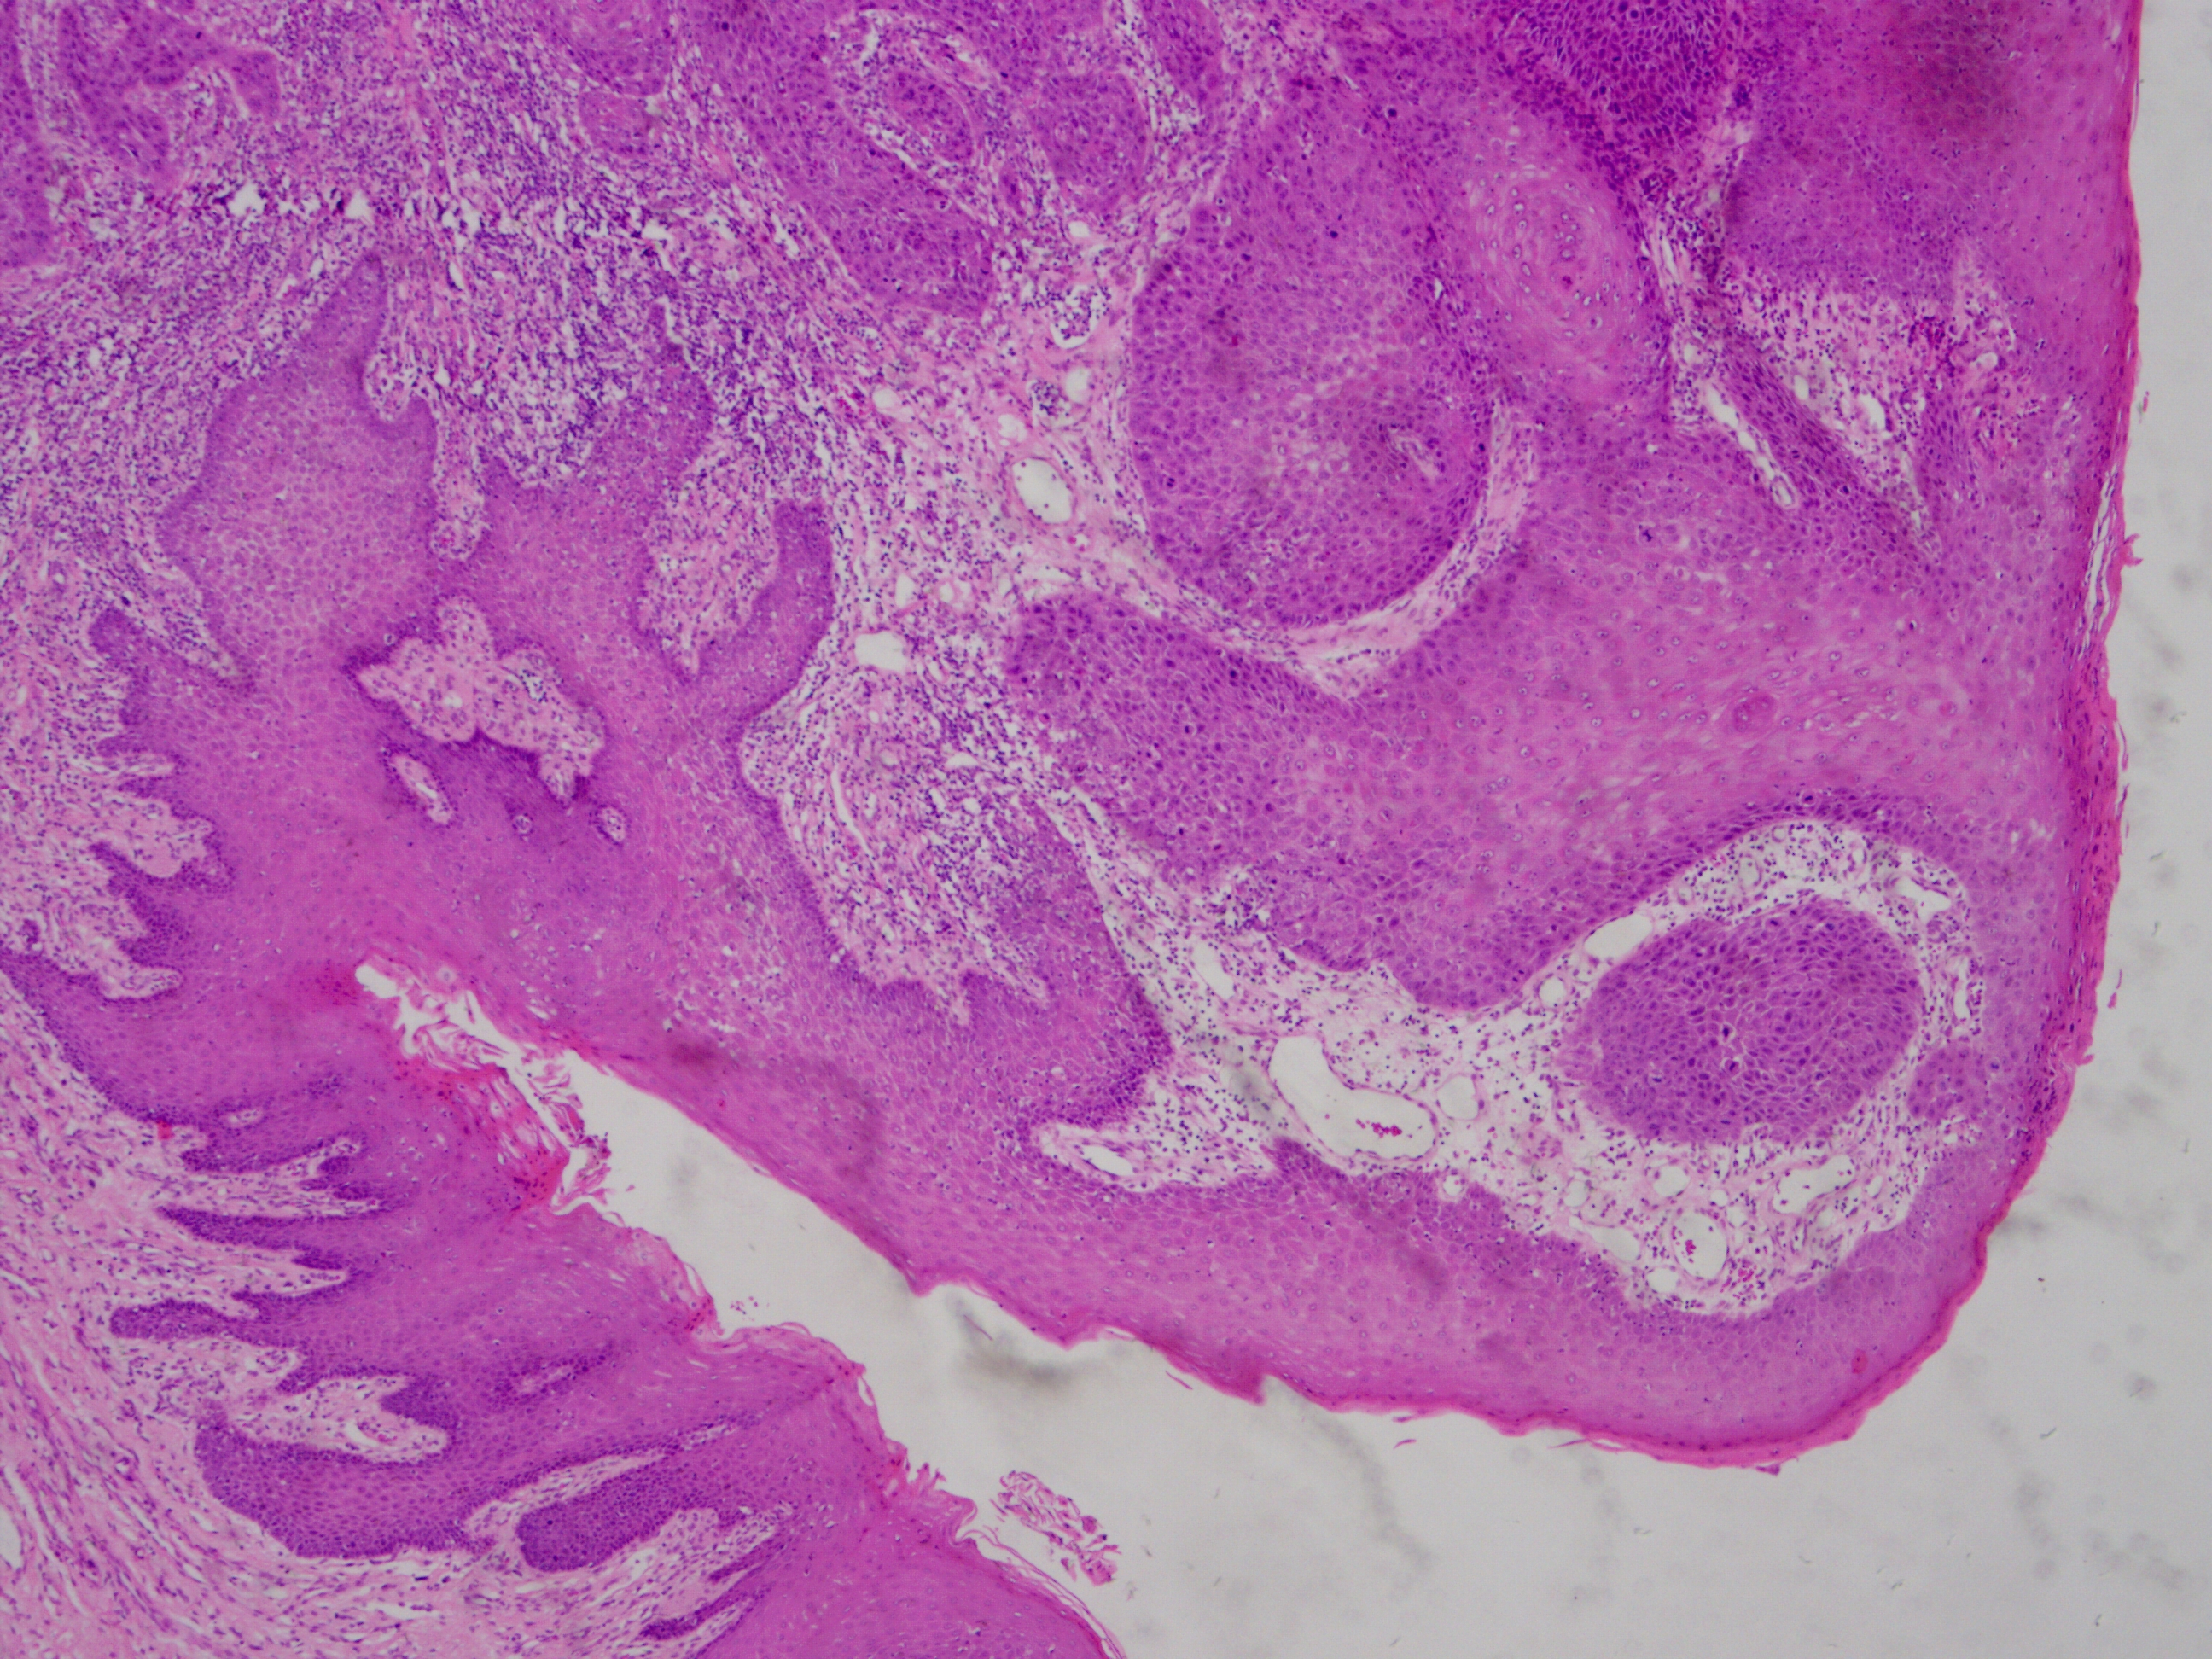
Figure 1. H&E, 4x objective.
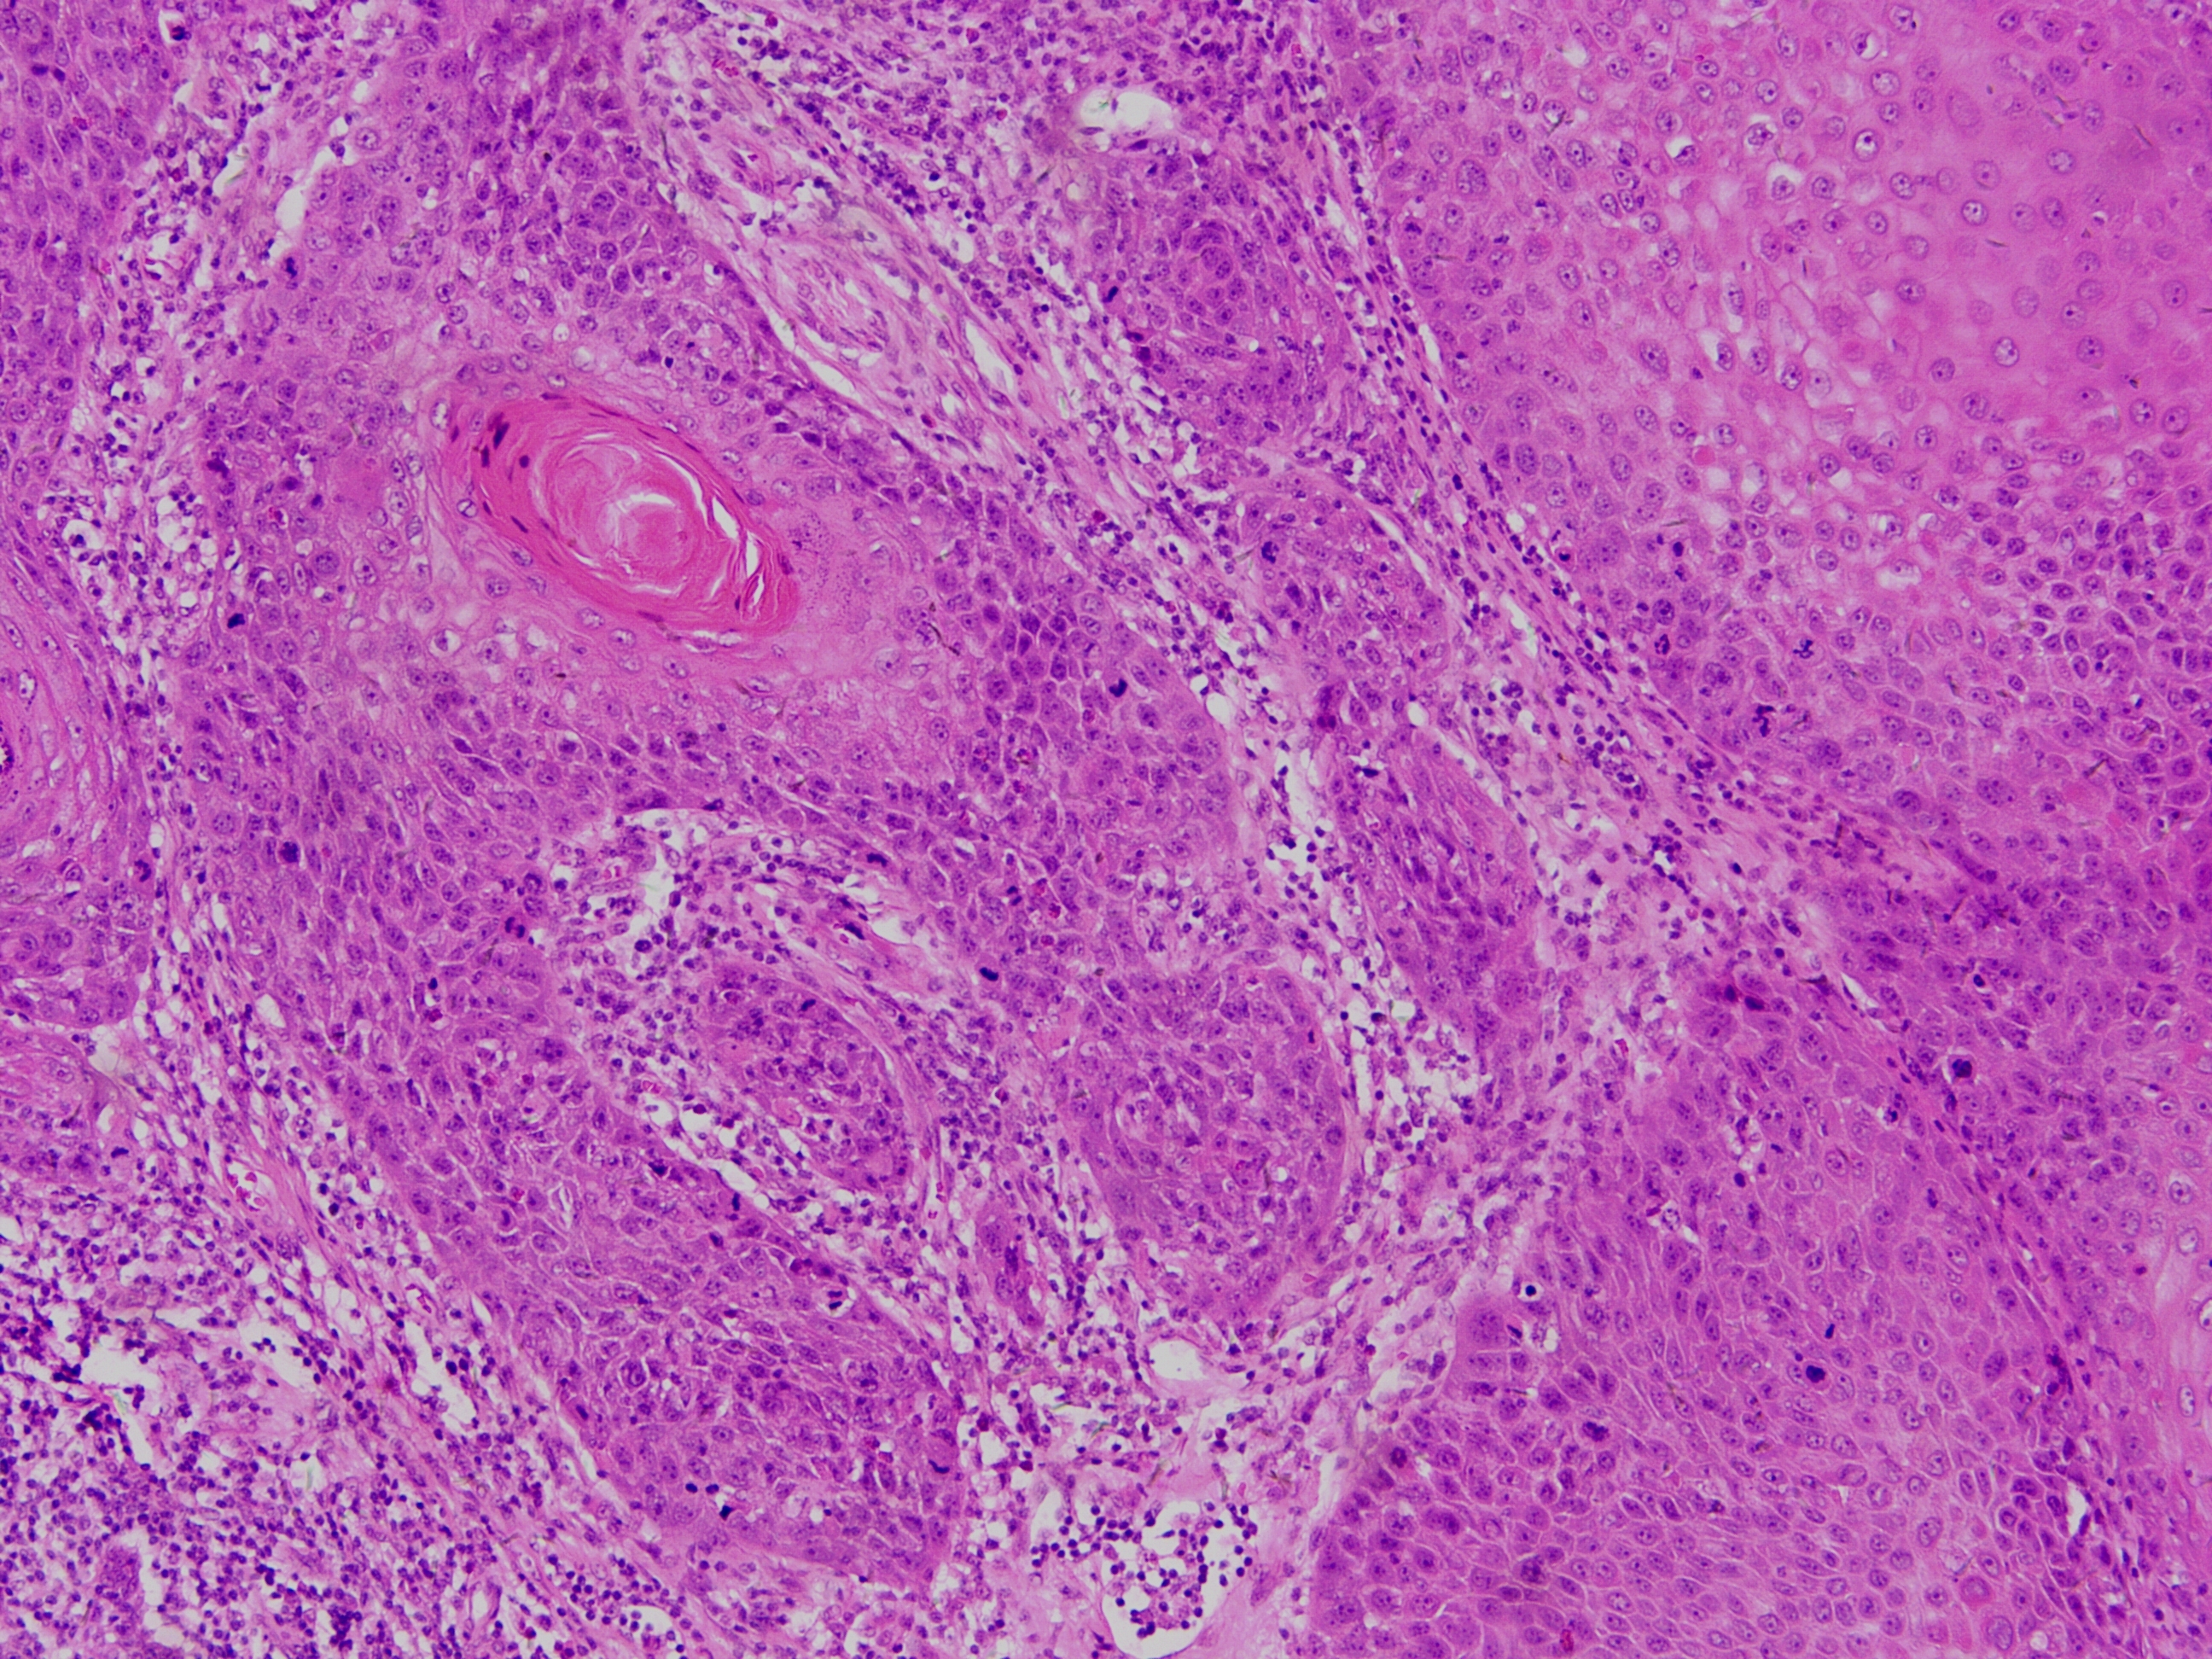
Figure 2. H&E, 10x objective.
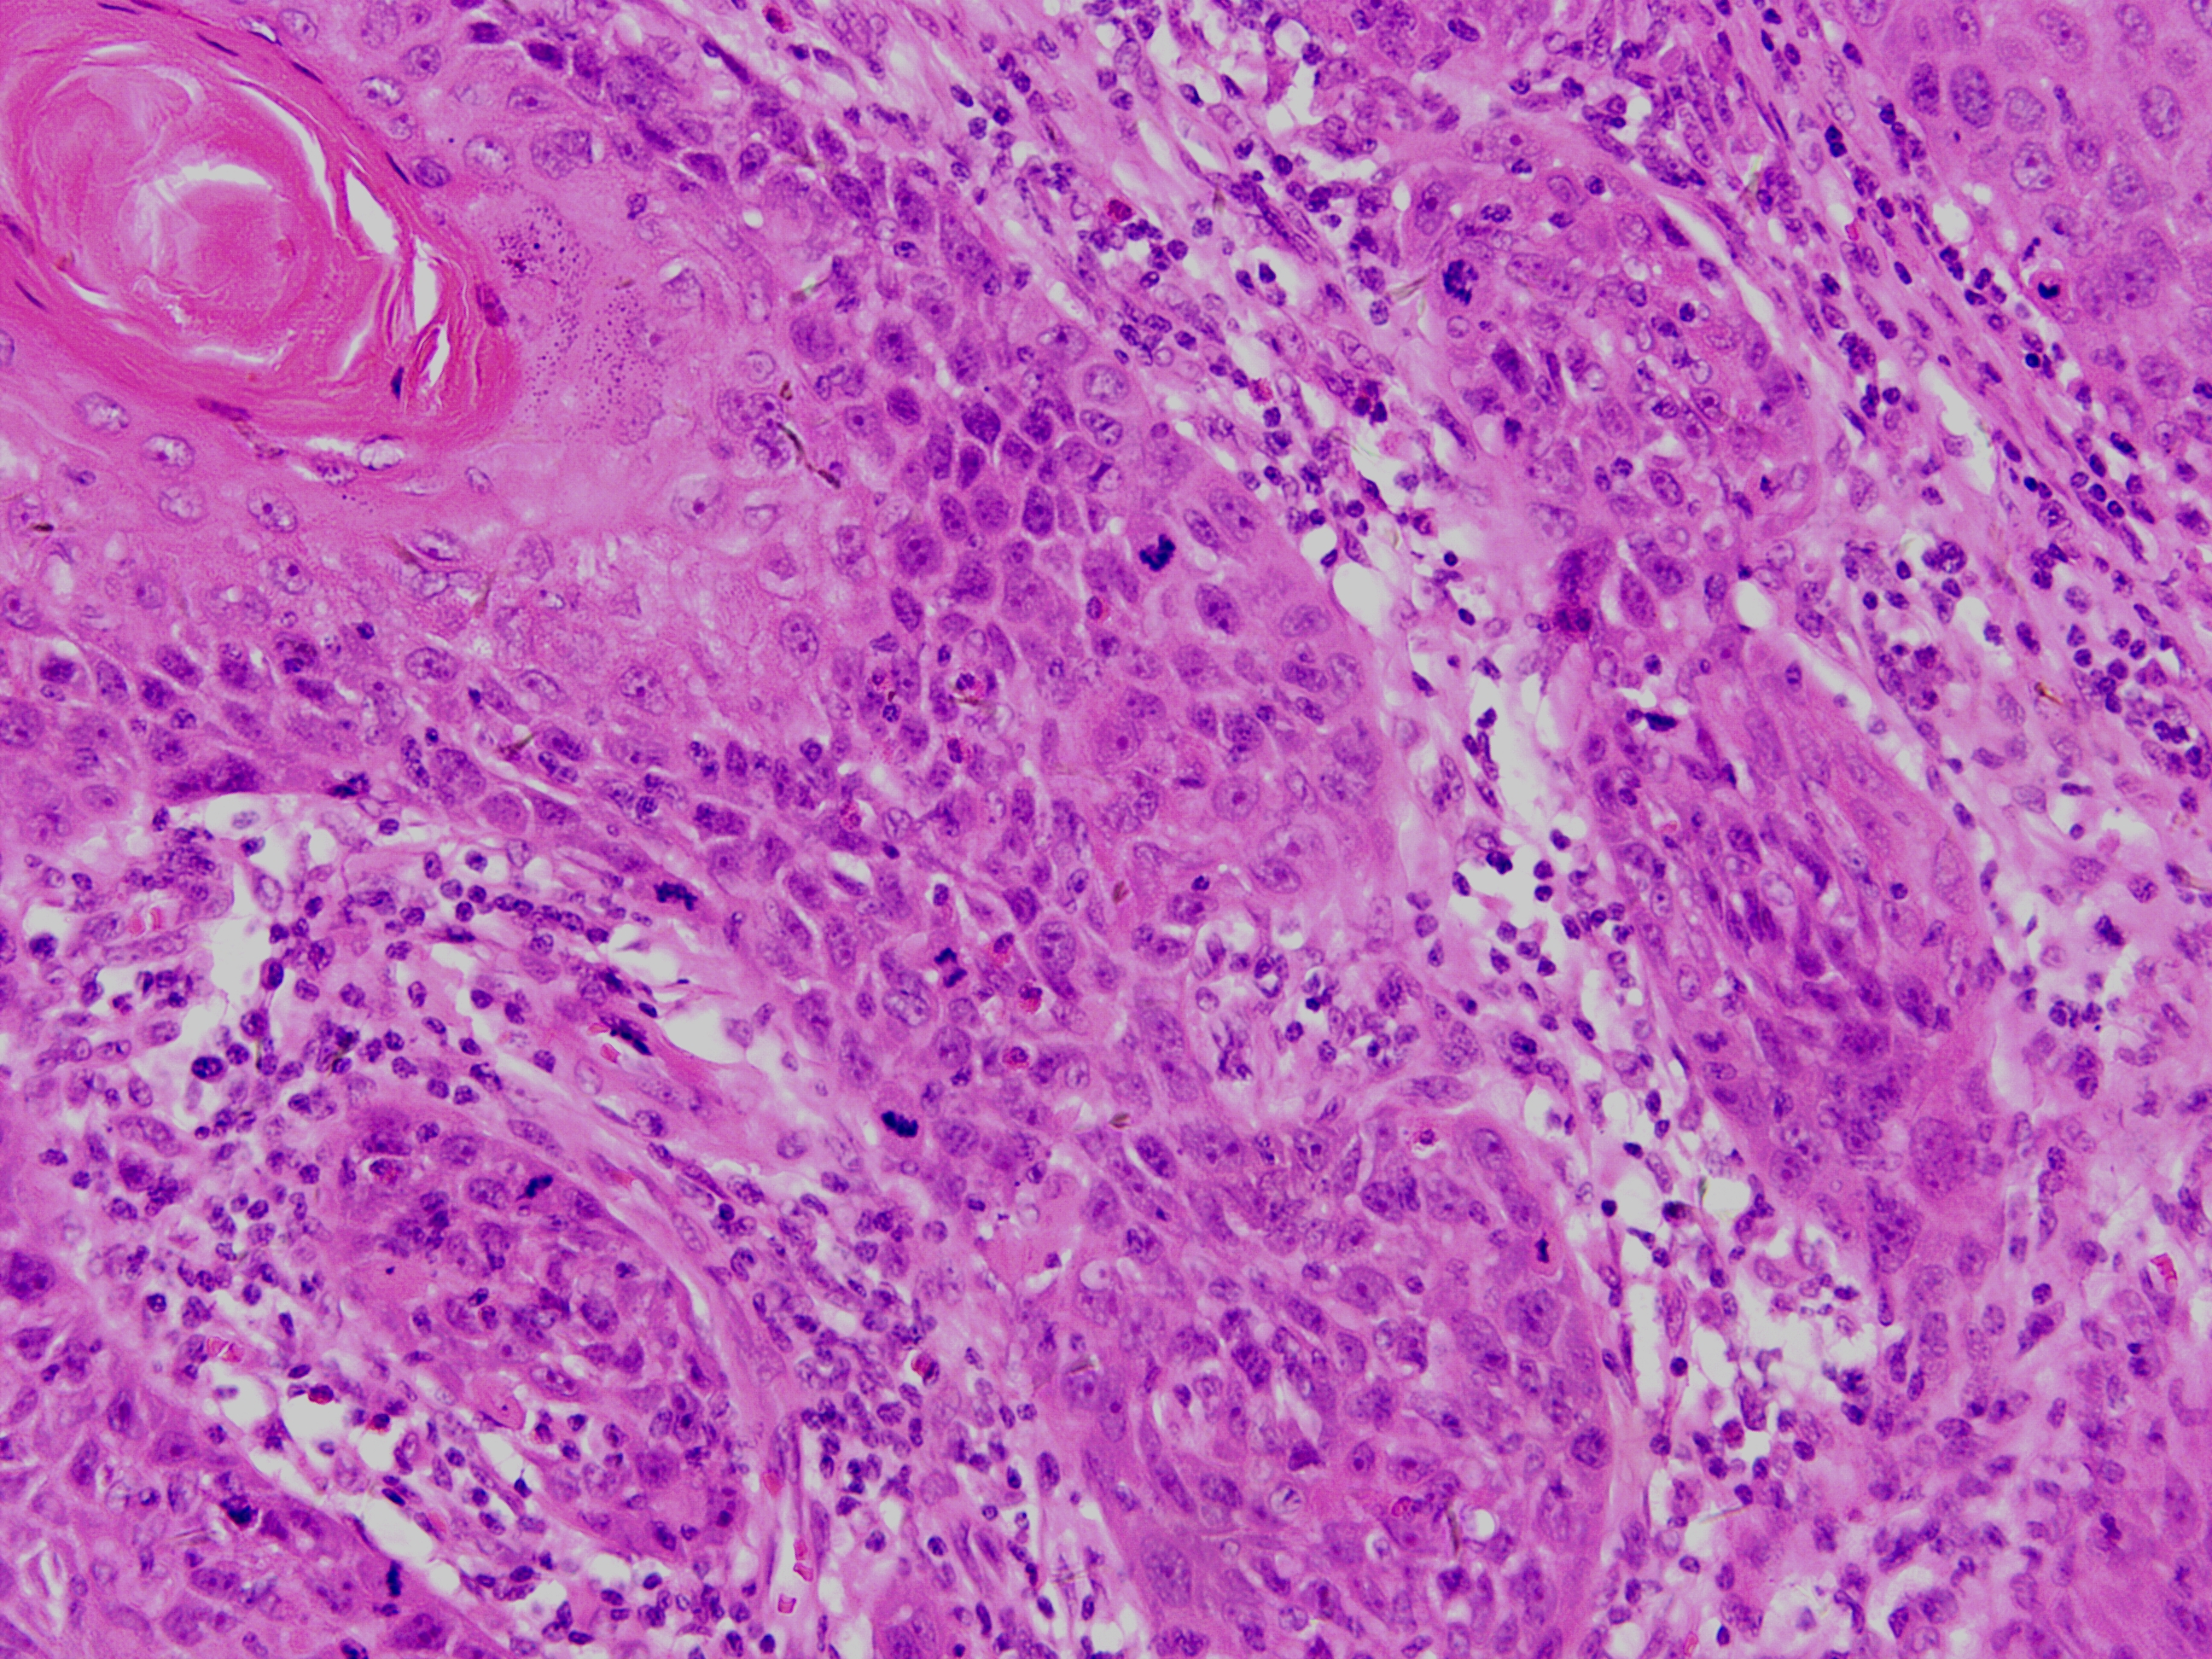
Figure 3. H&E, 20x objective.
H&E section from the tongue showing the lesion.
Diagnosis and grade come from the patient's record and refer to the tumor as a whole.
Pathology gave a diagnosis of well differentiated squamous cell carcinoma of the tongue.